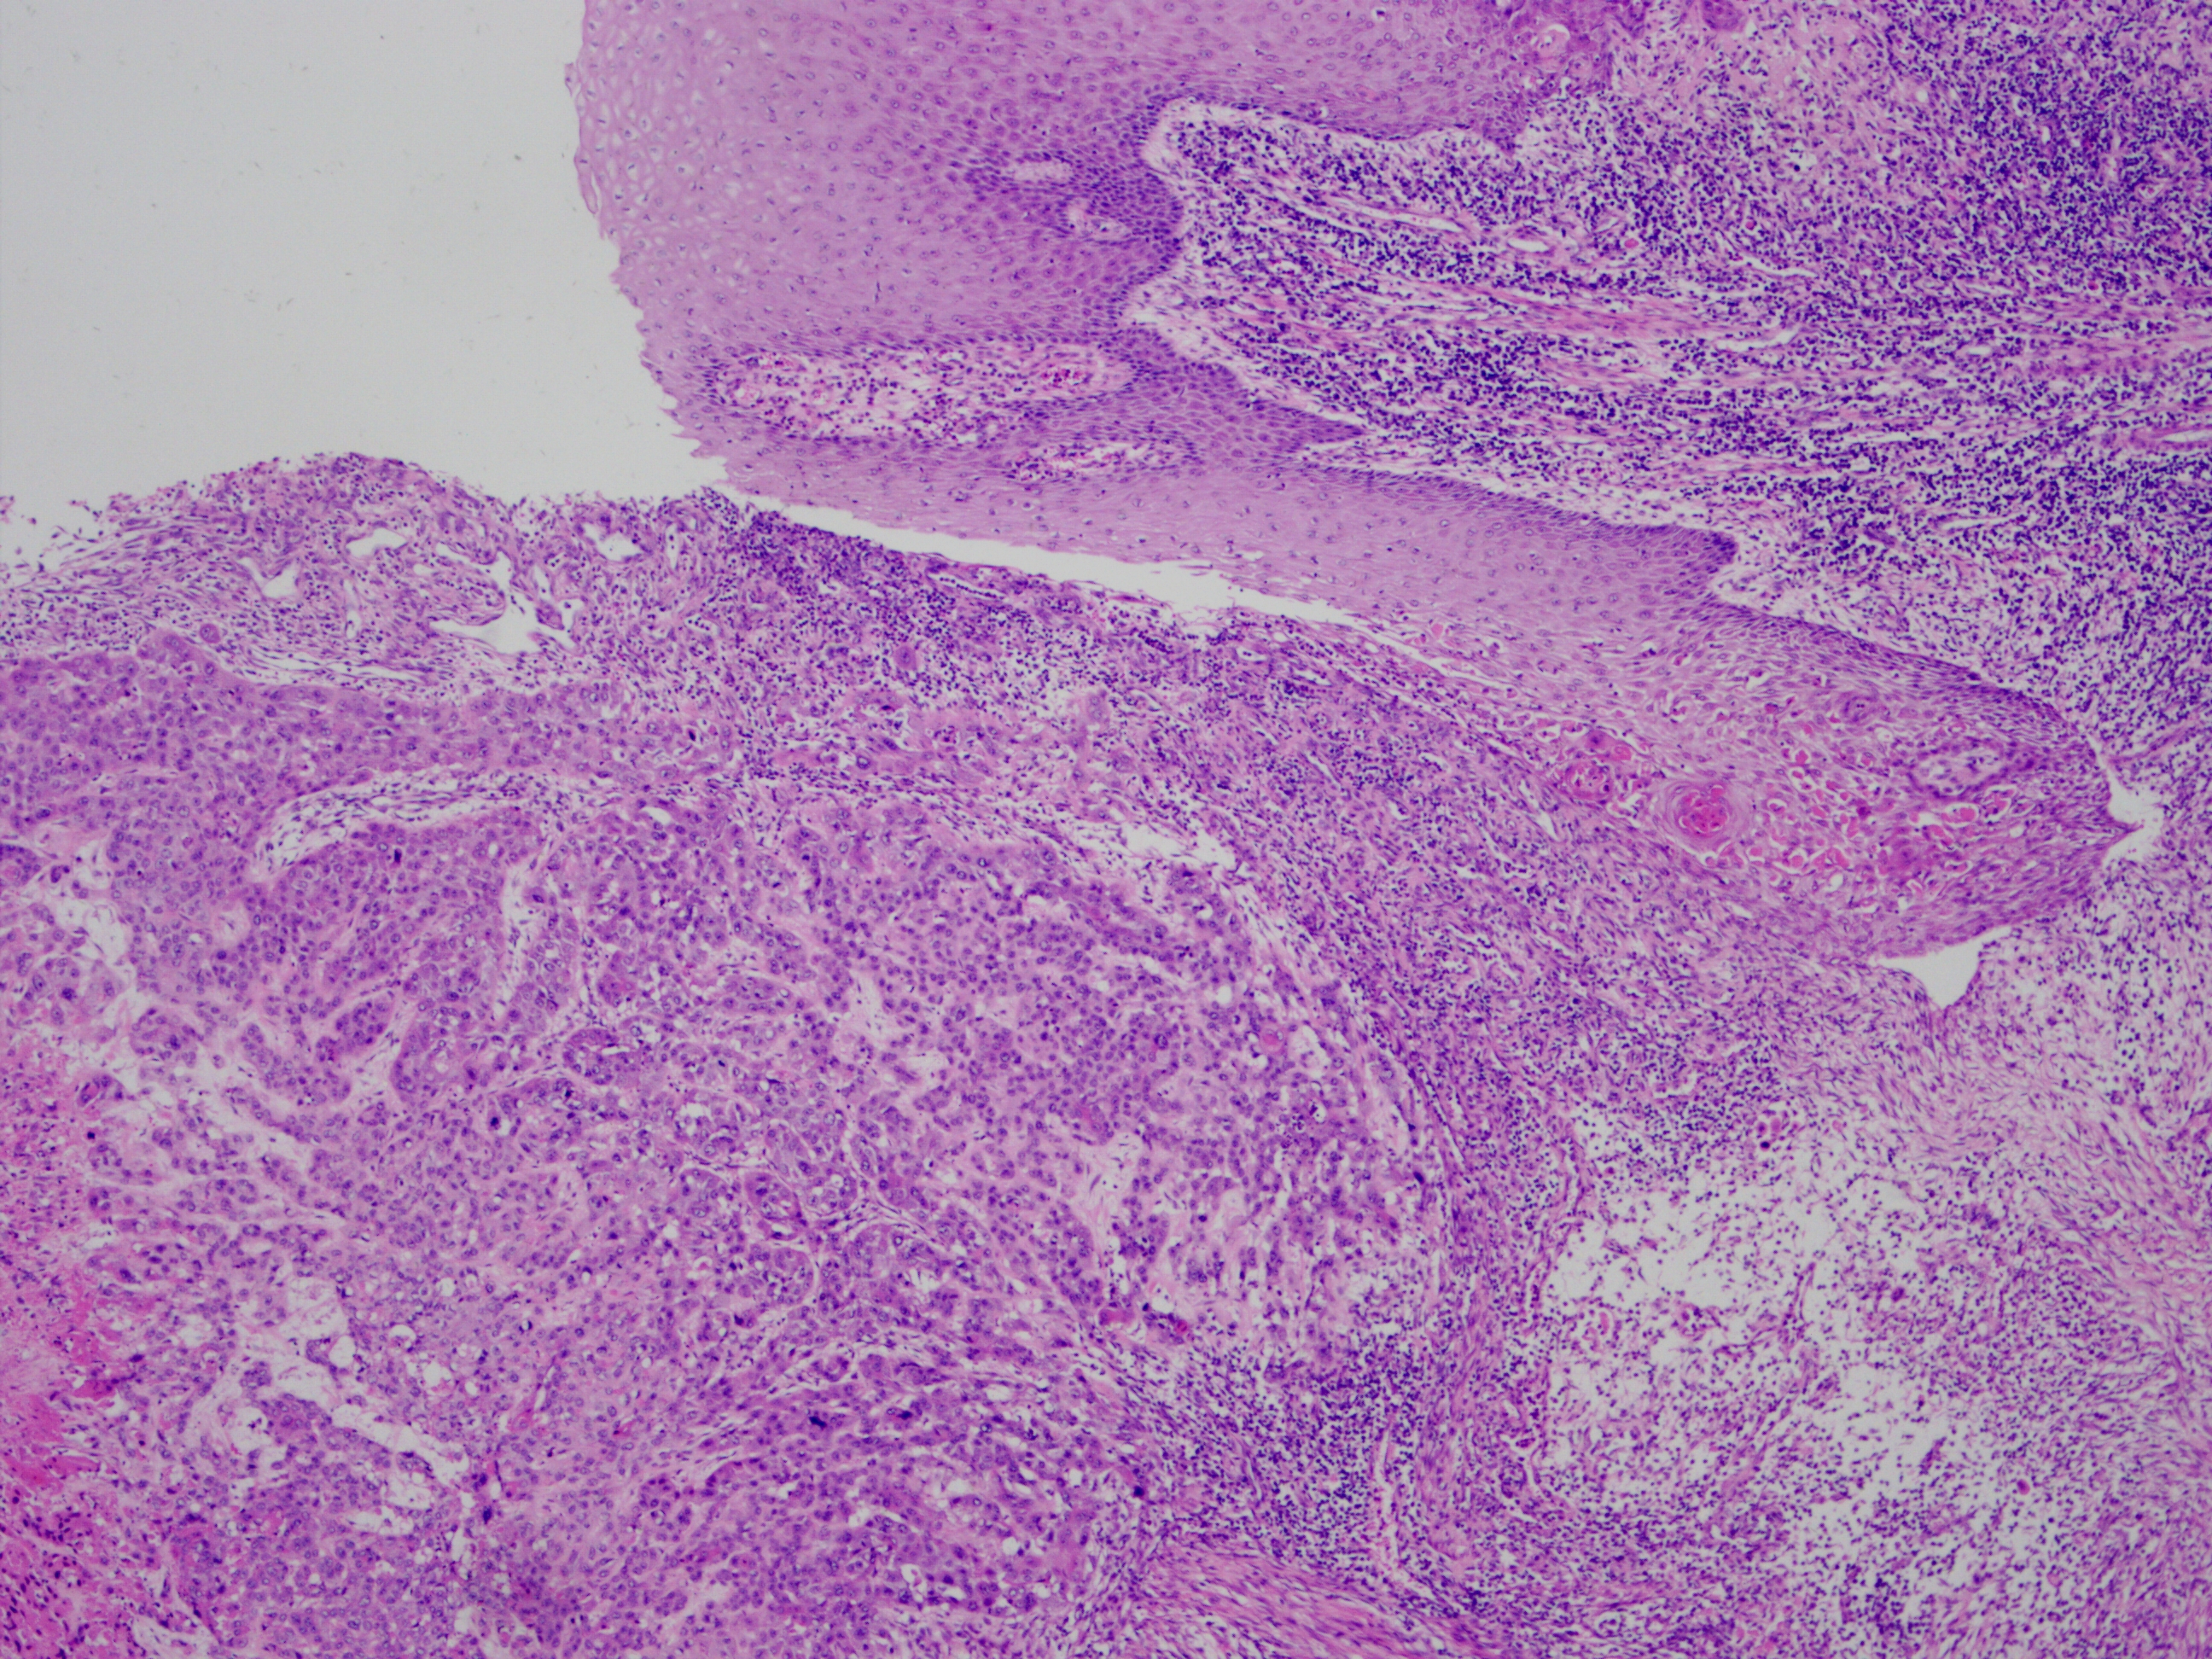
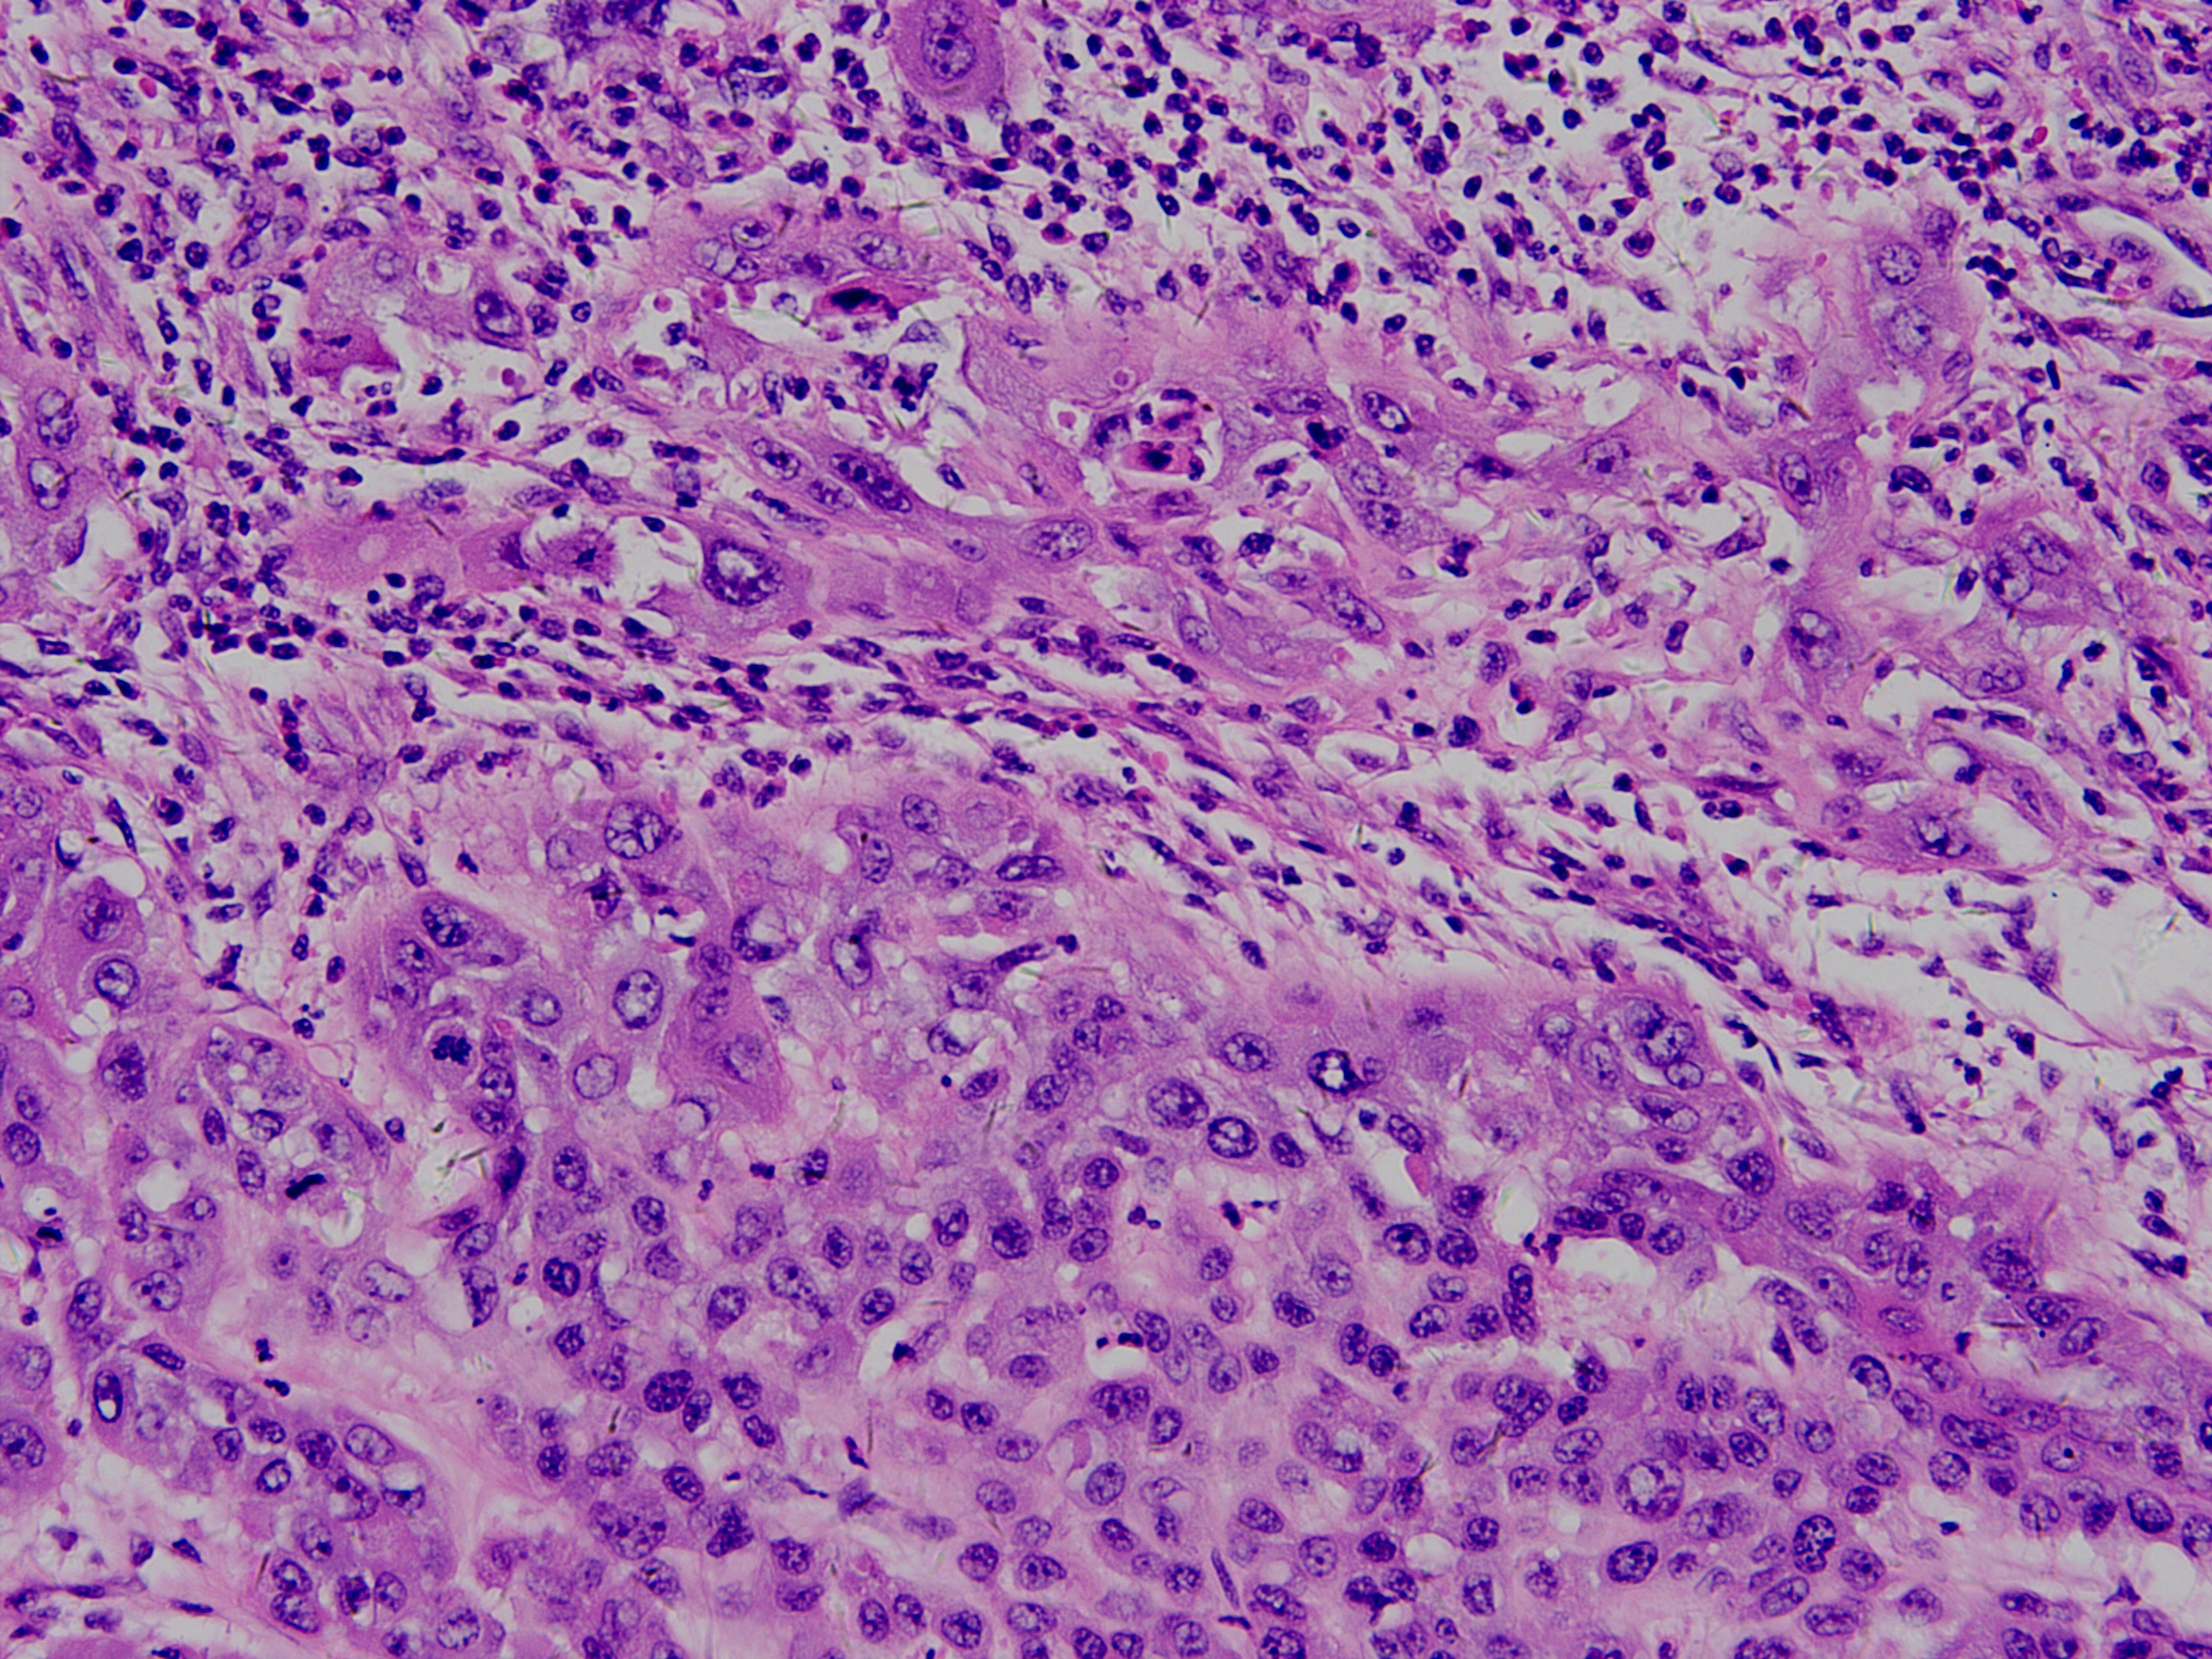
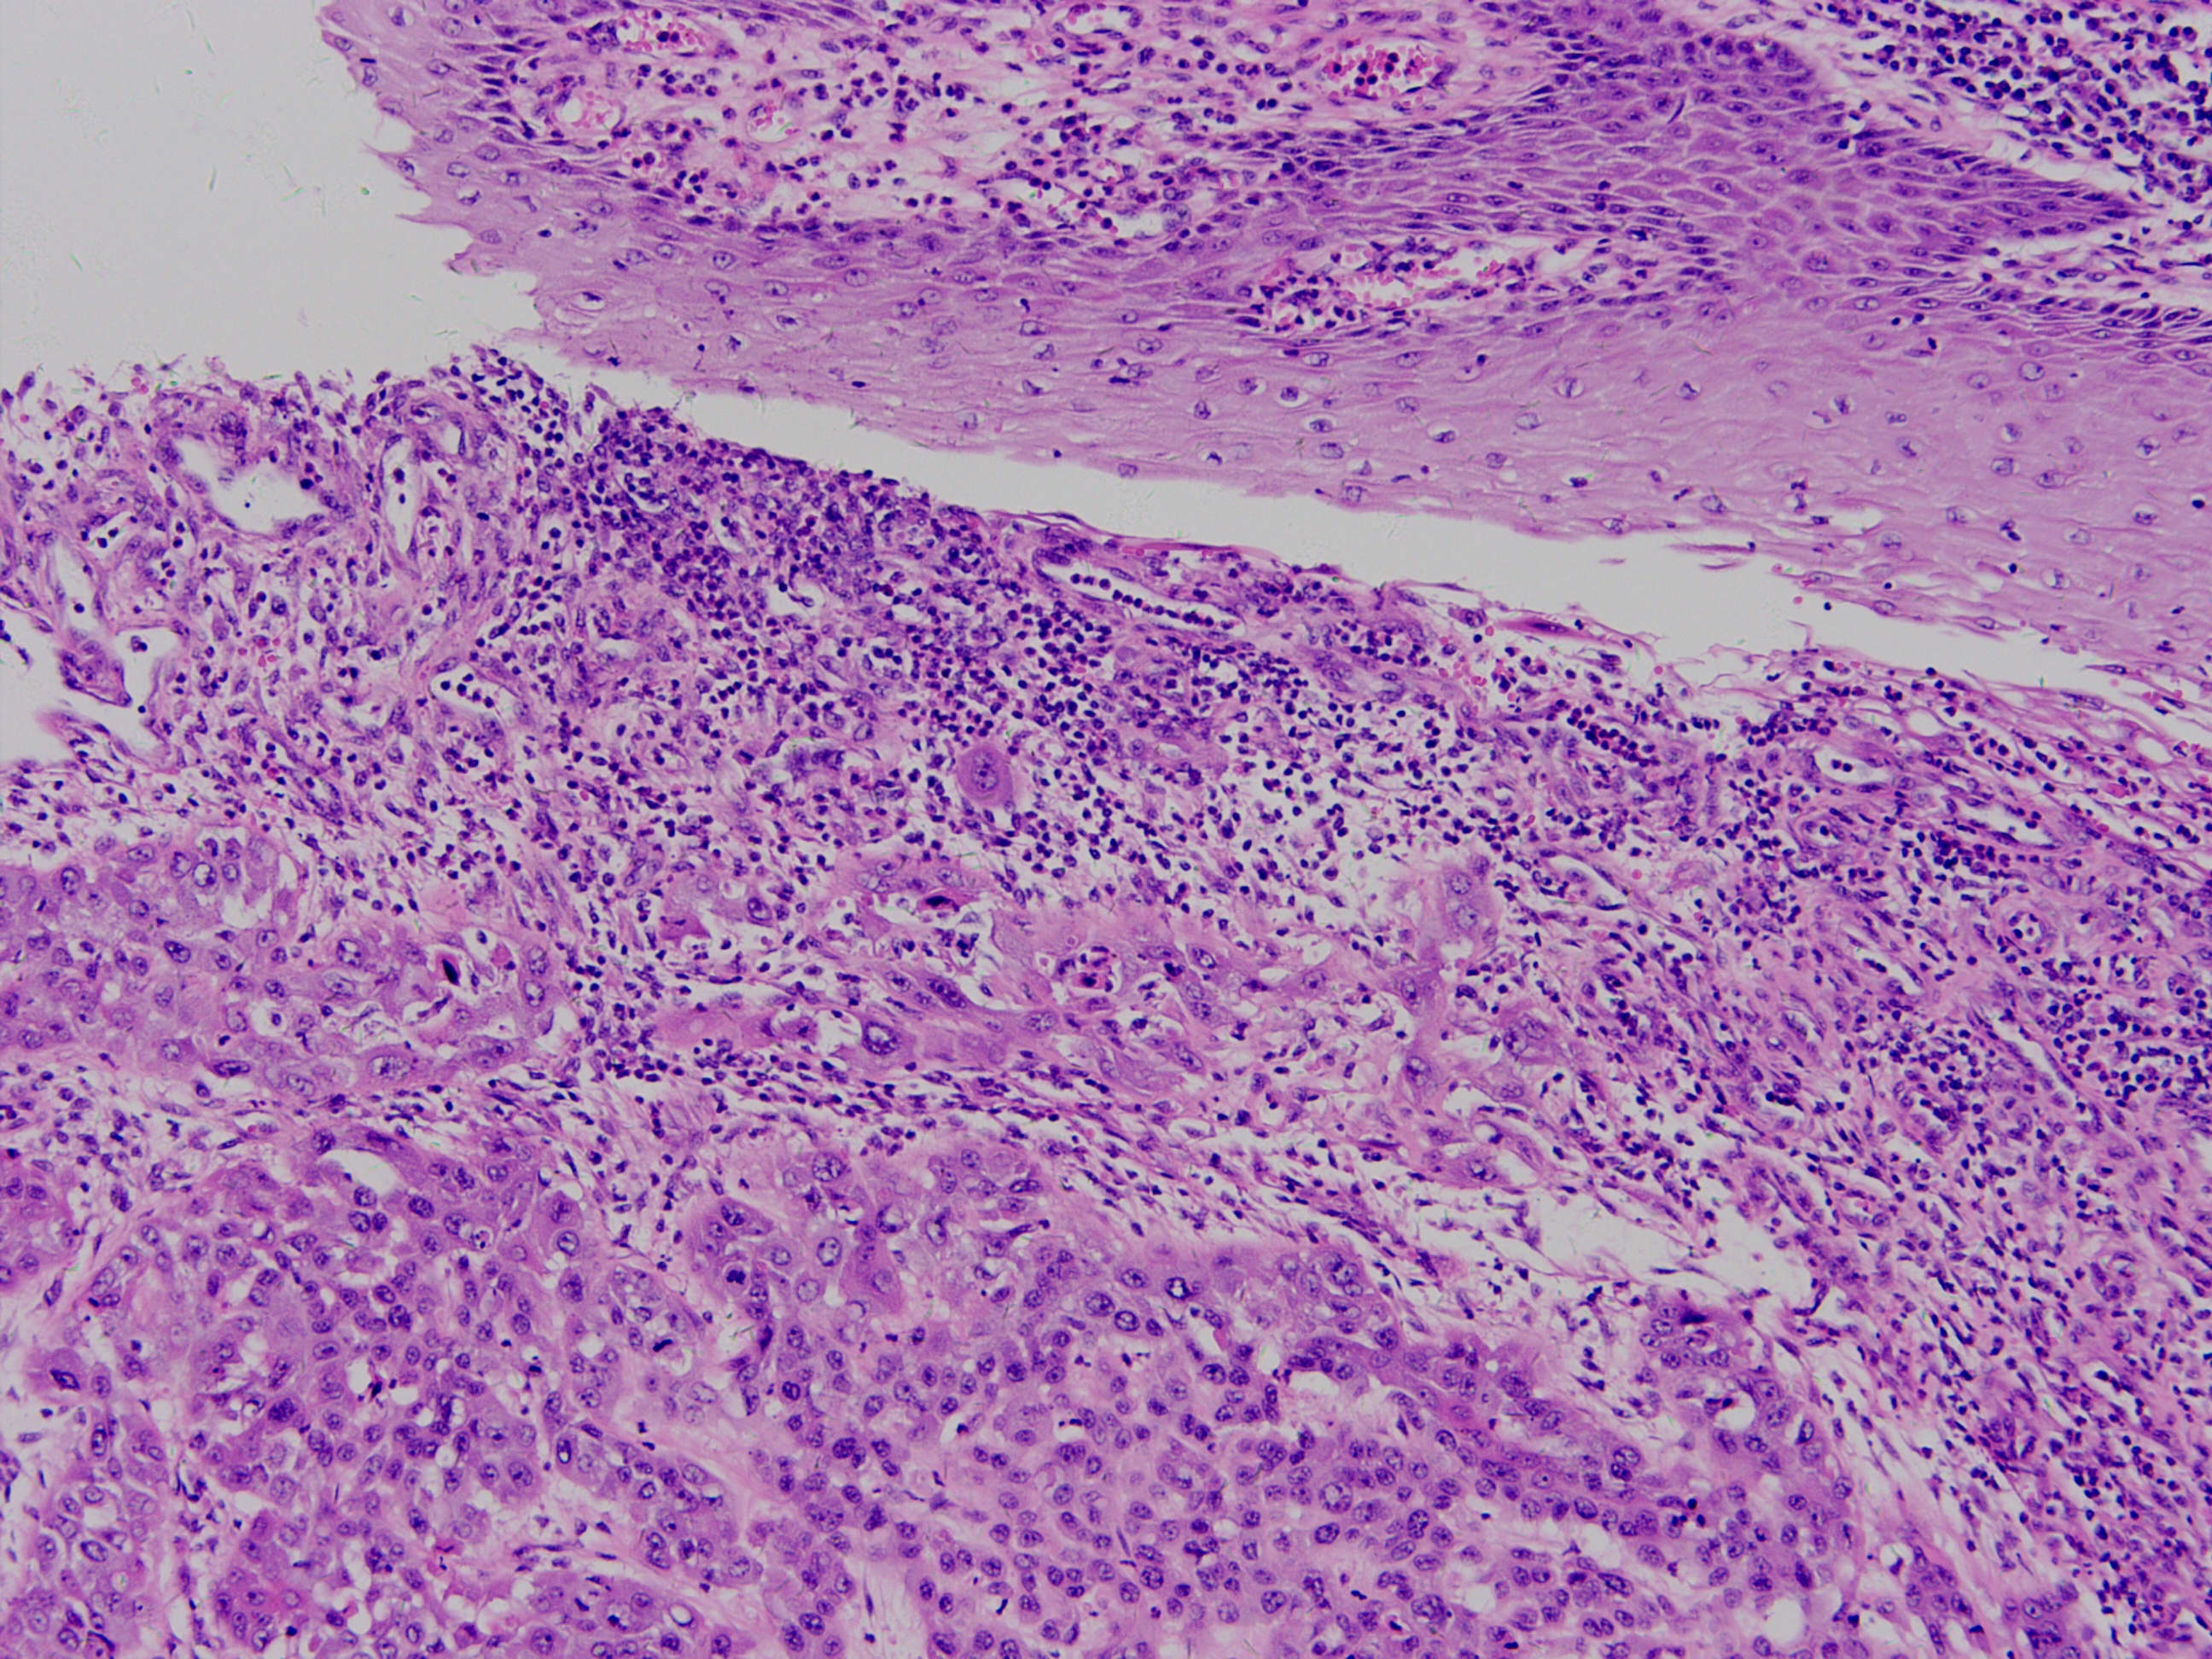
Paraffin section from the gingiva or jaw, H&E: three views of one area from the tumor at original magnifications of x40, x200 and x100, in that order.
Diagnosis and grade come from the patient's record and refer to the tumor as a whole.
Diagnosis: squamous cell carcinoma
Differentiation: poorly differentiated